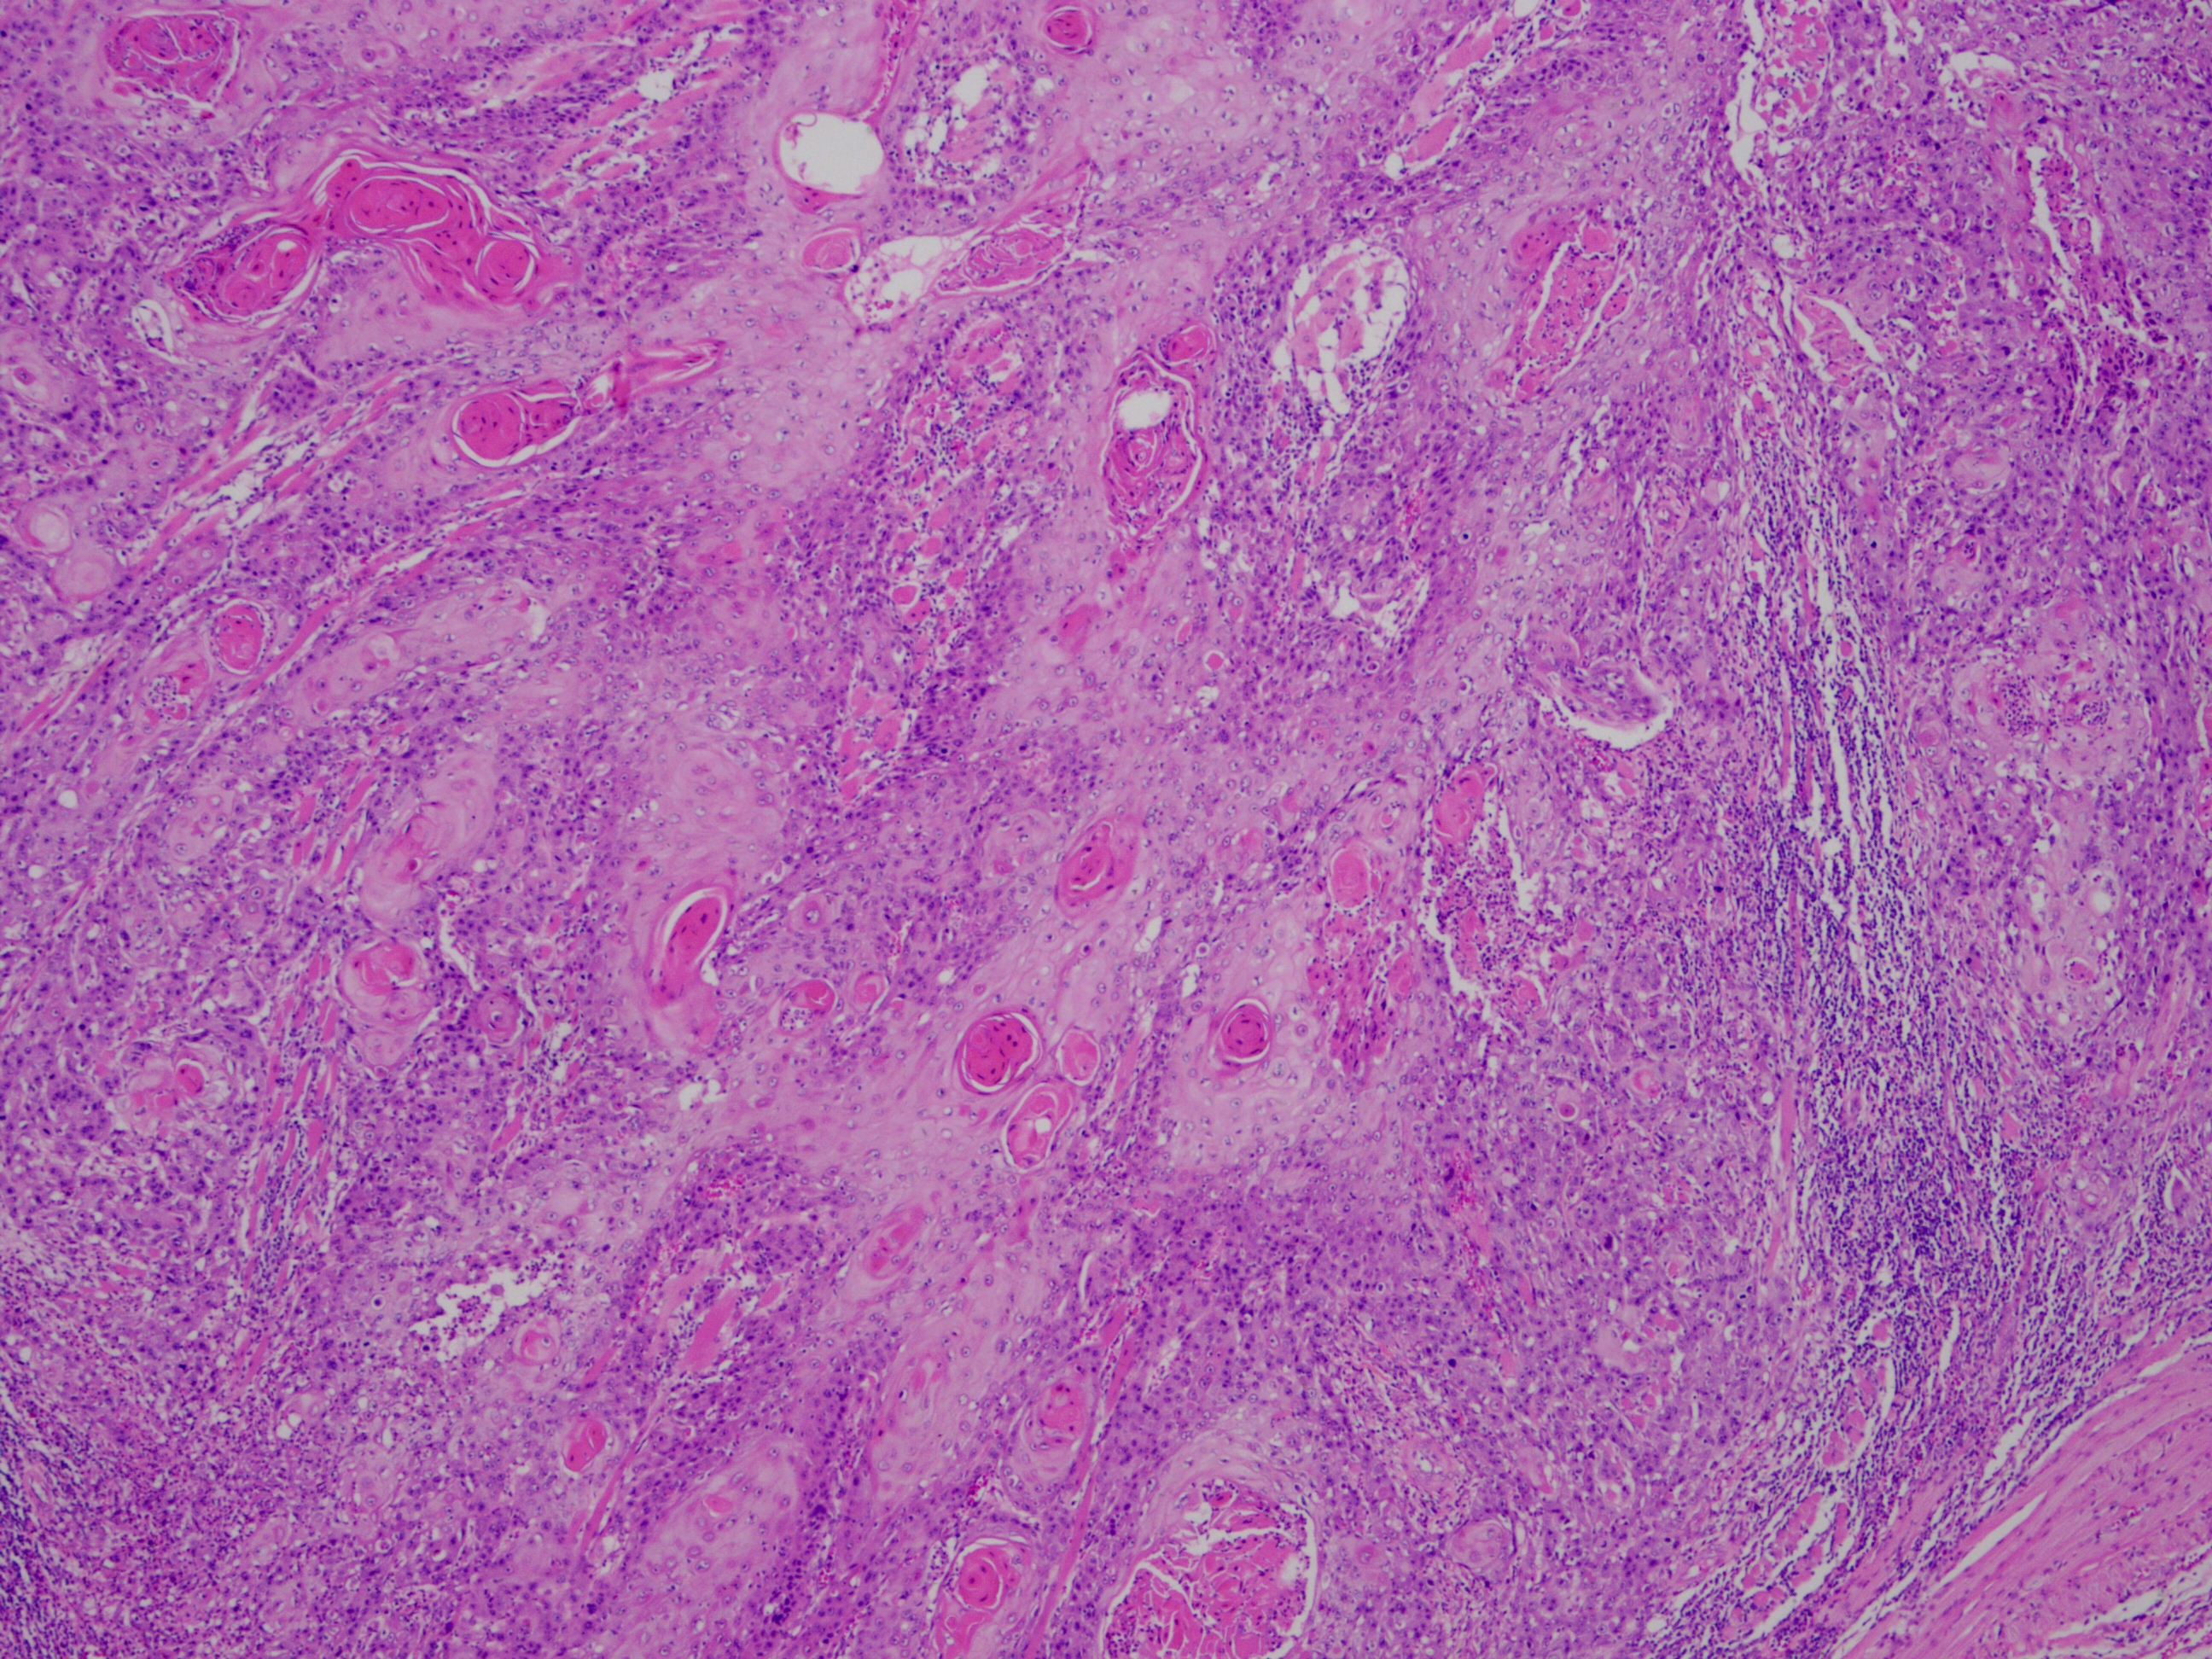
Figure 1. H&E, ×40.
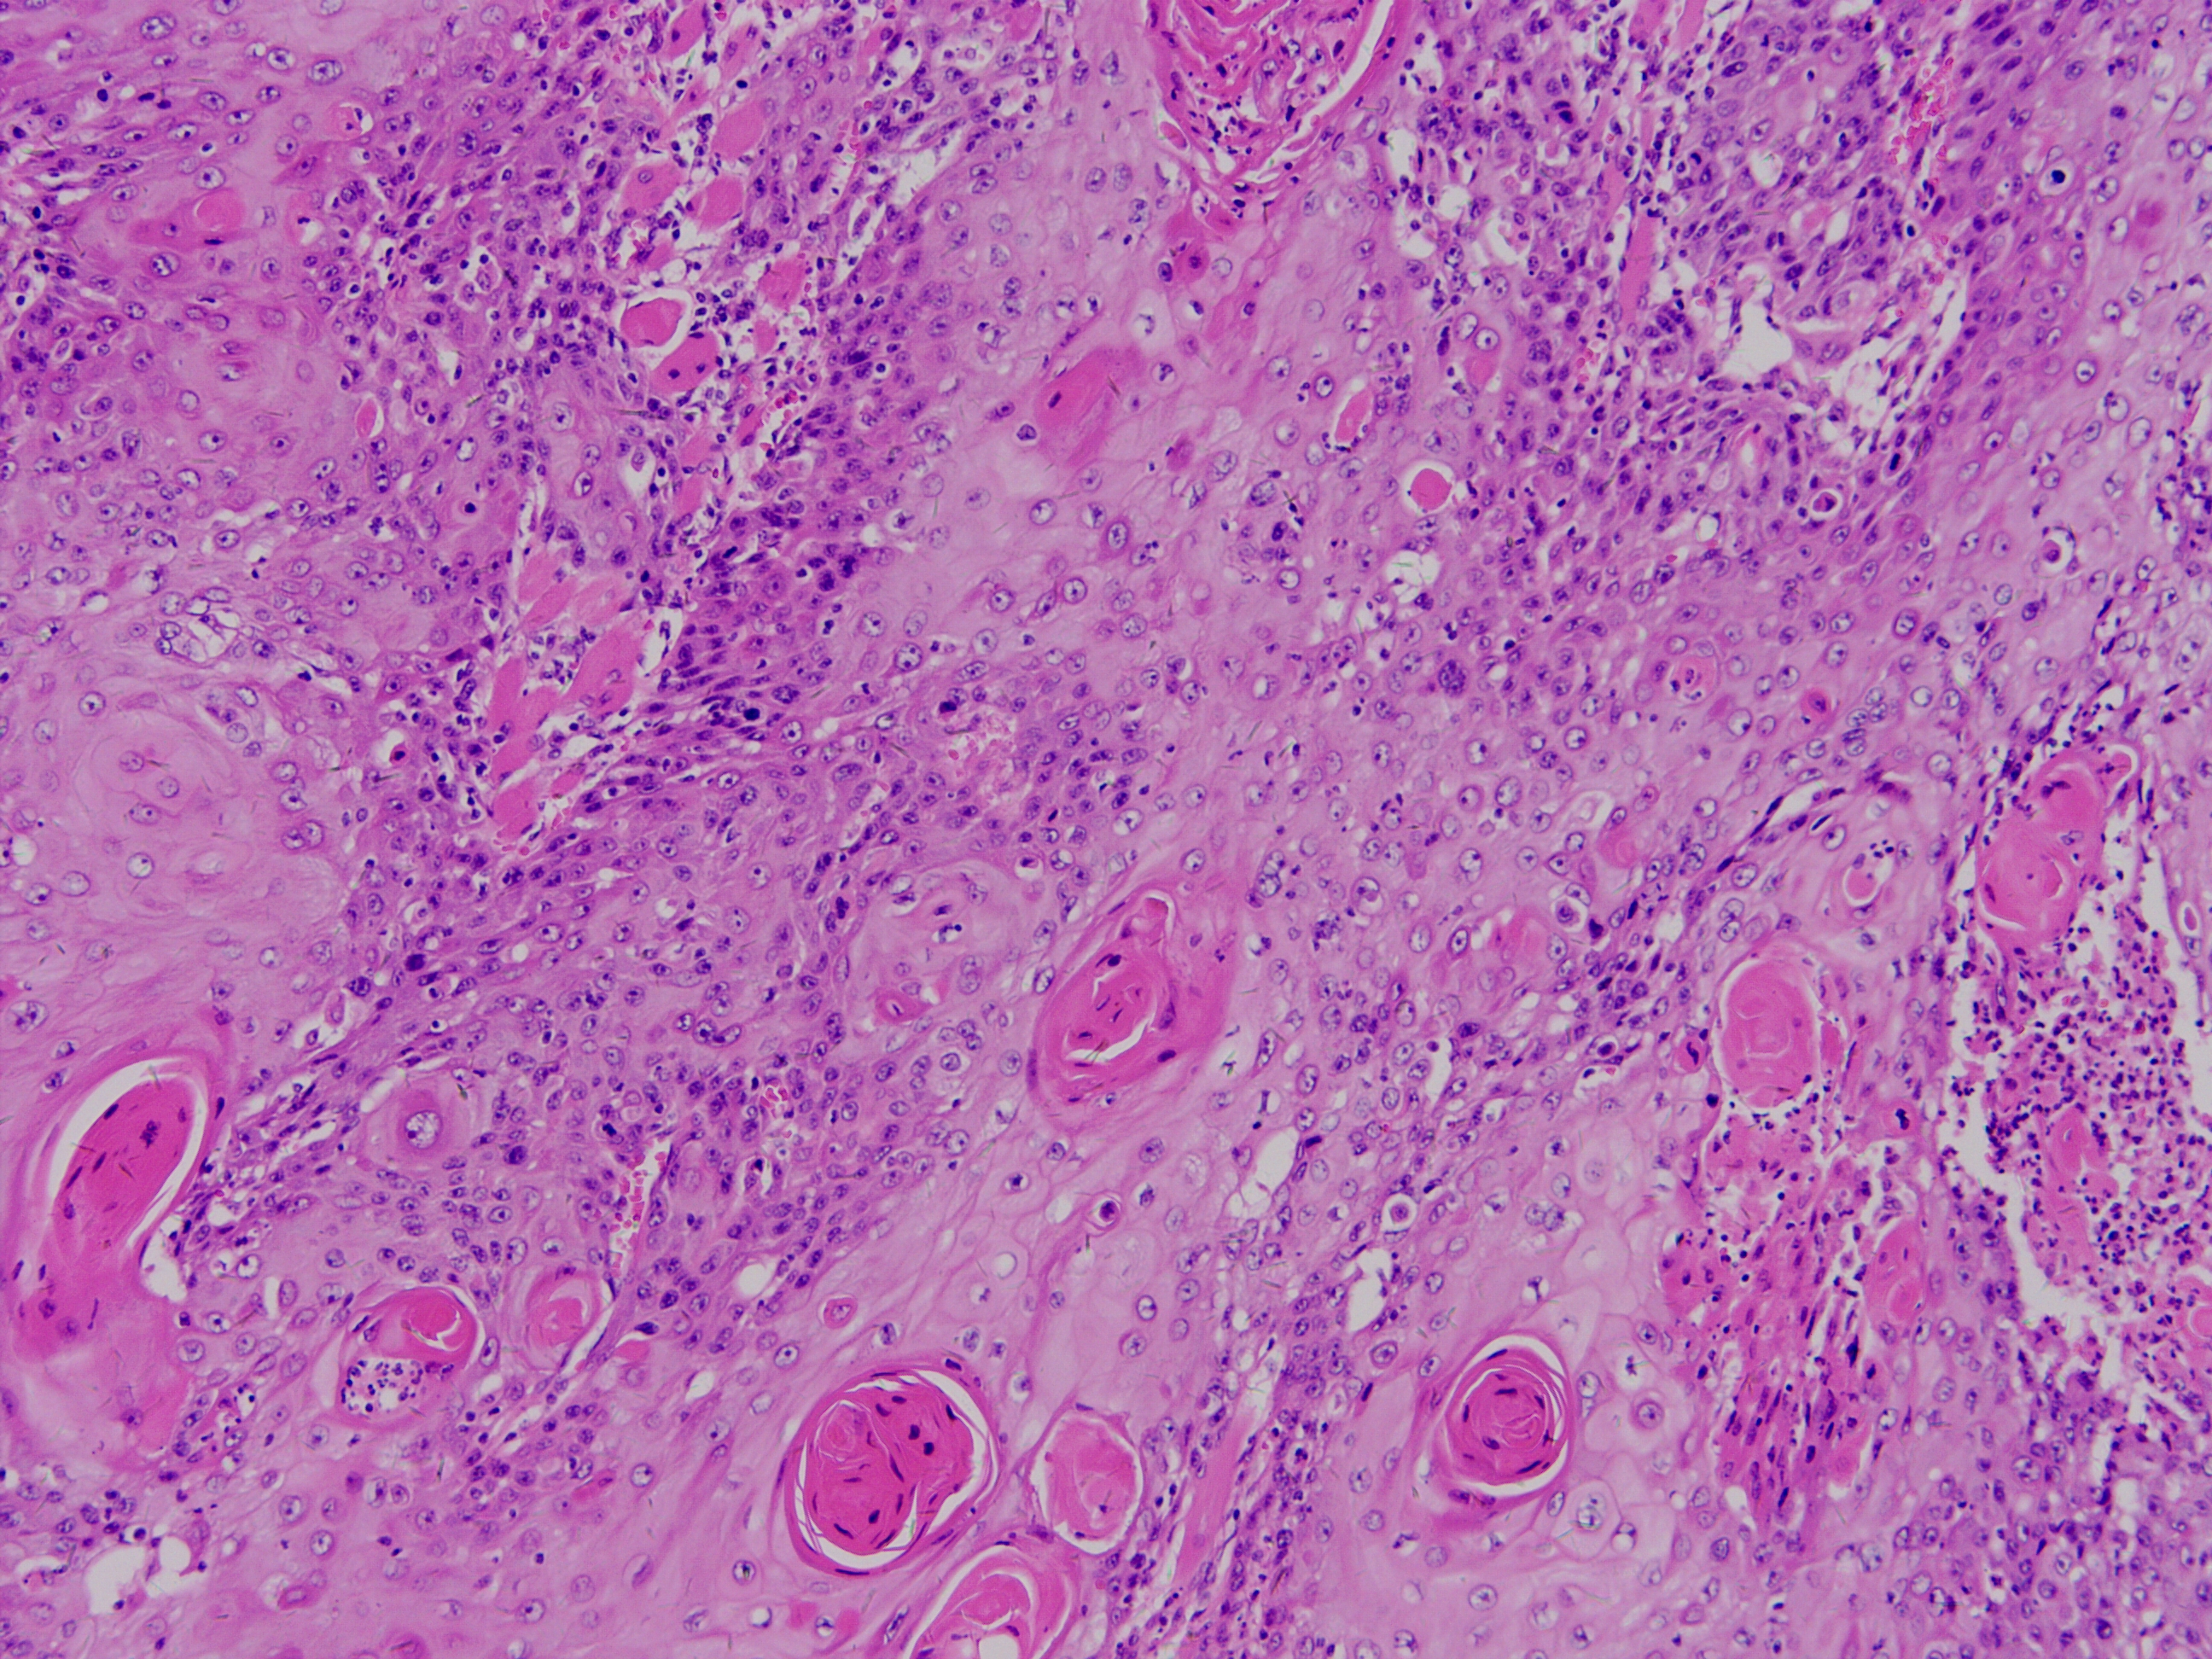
Figure 2. H&E, ×100.
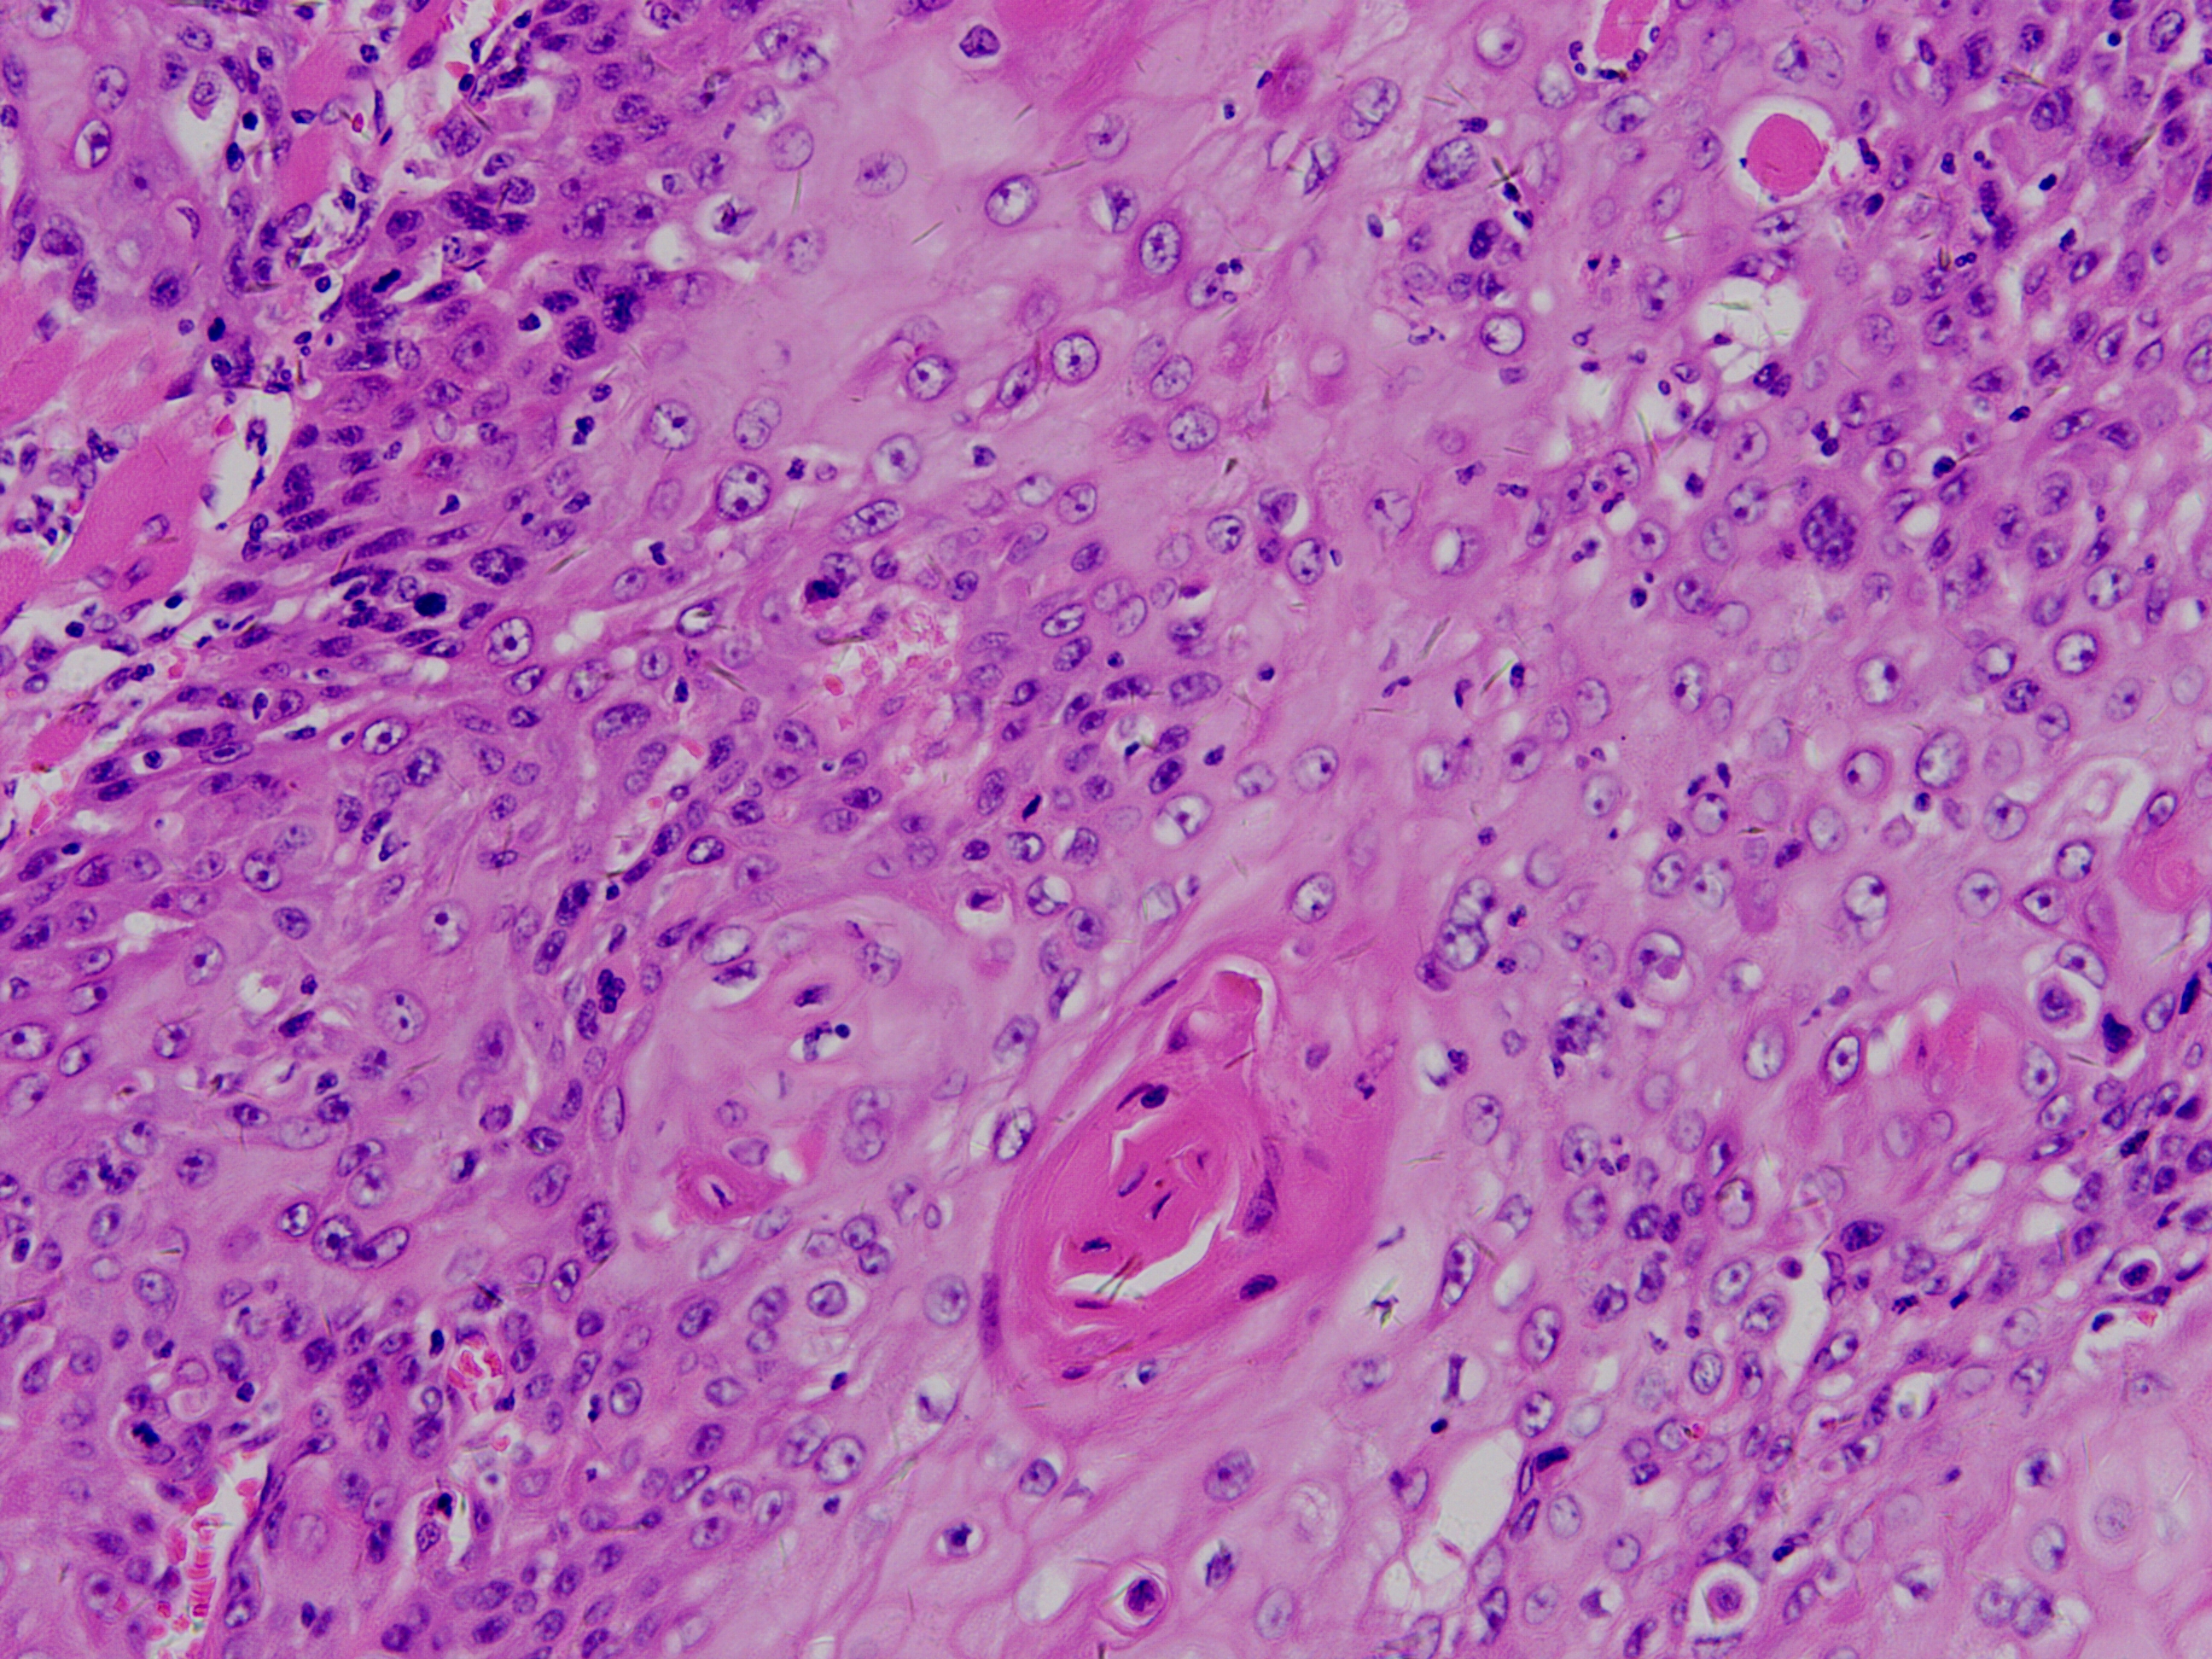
Figure 3. H&E, ×200.
Hematoxylin and eosin section from the tongue, with the central part of the tumor photographed through the microscope.
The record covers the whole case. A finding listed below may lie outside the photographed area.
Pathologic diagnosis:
Squamous cell carcinoma, well differentiated.
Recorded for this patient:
The record also documents lymph node metastasis. The record does not list vascular invasion or perineural invasion. The record gives the resection margin as negative.